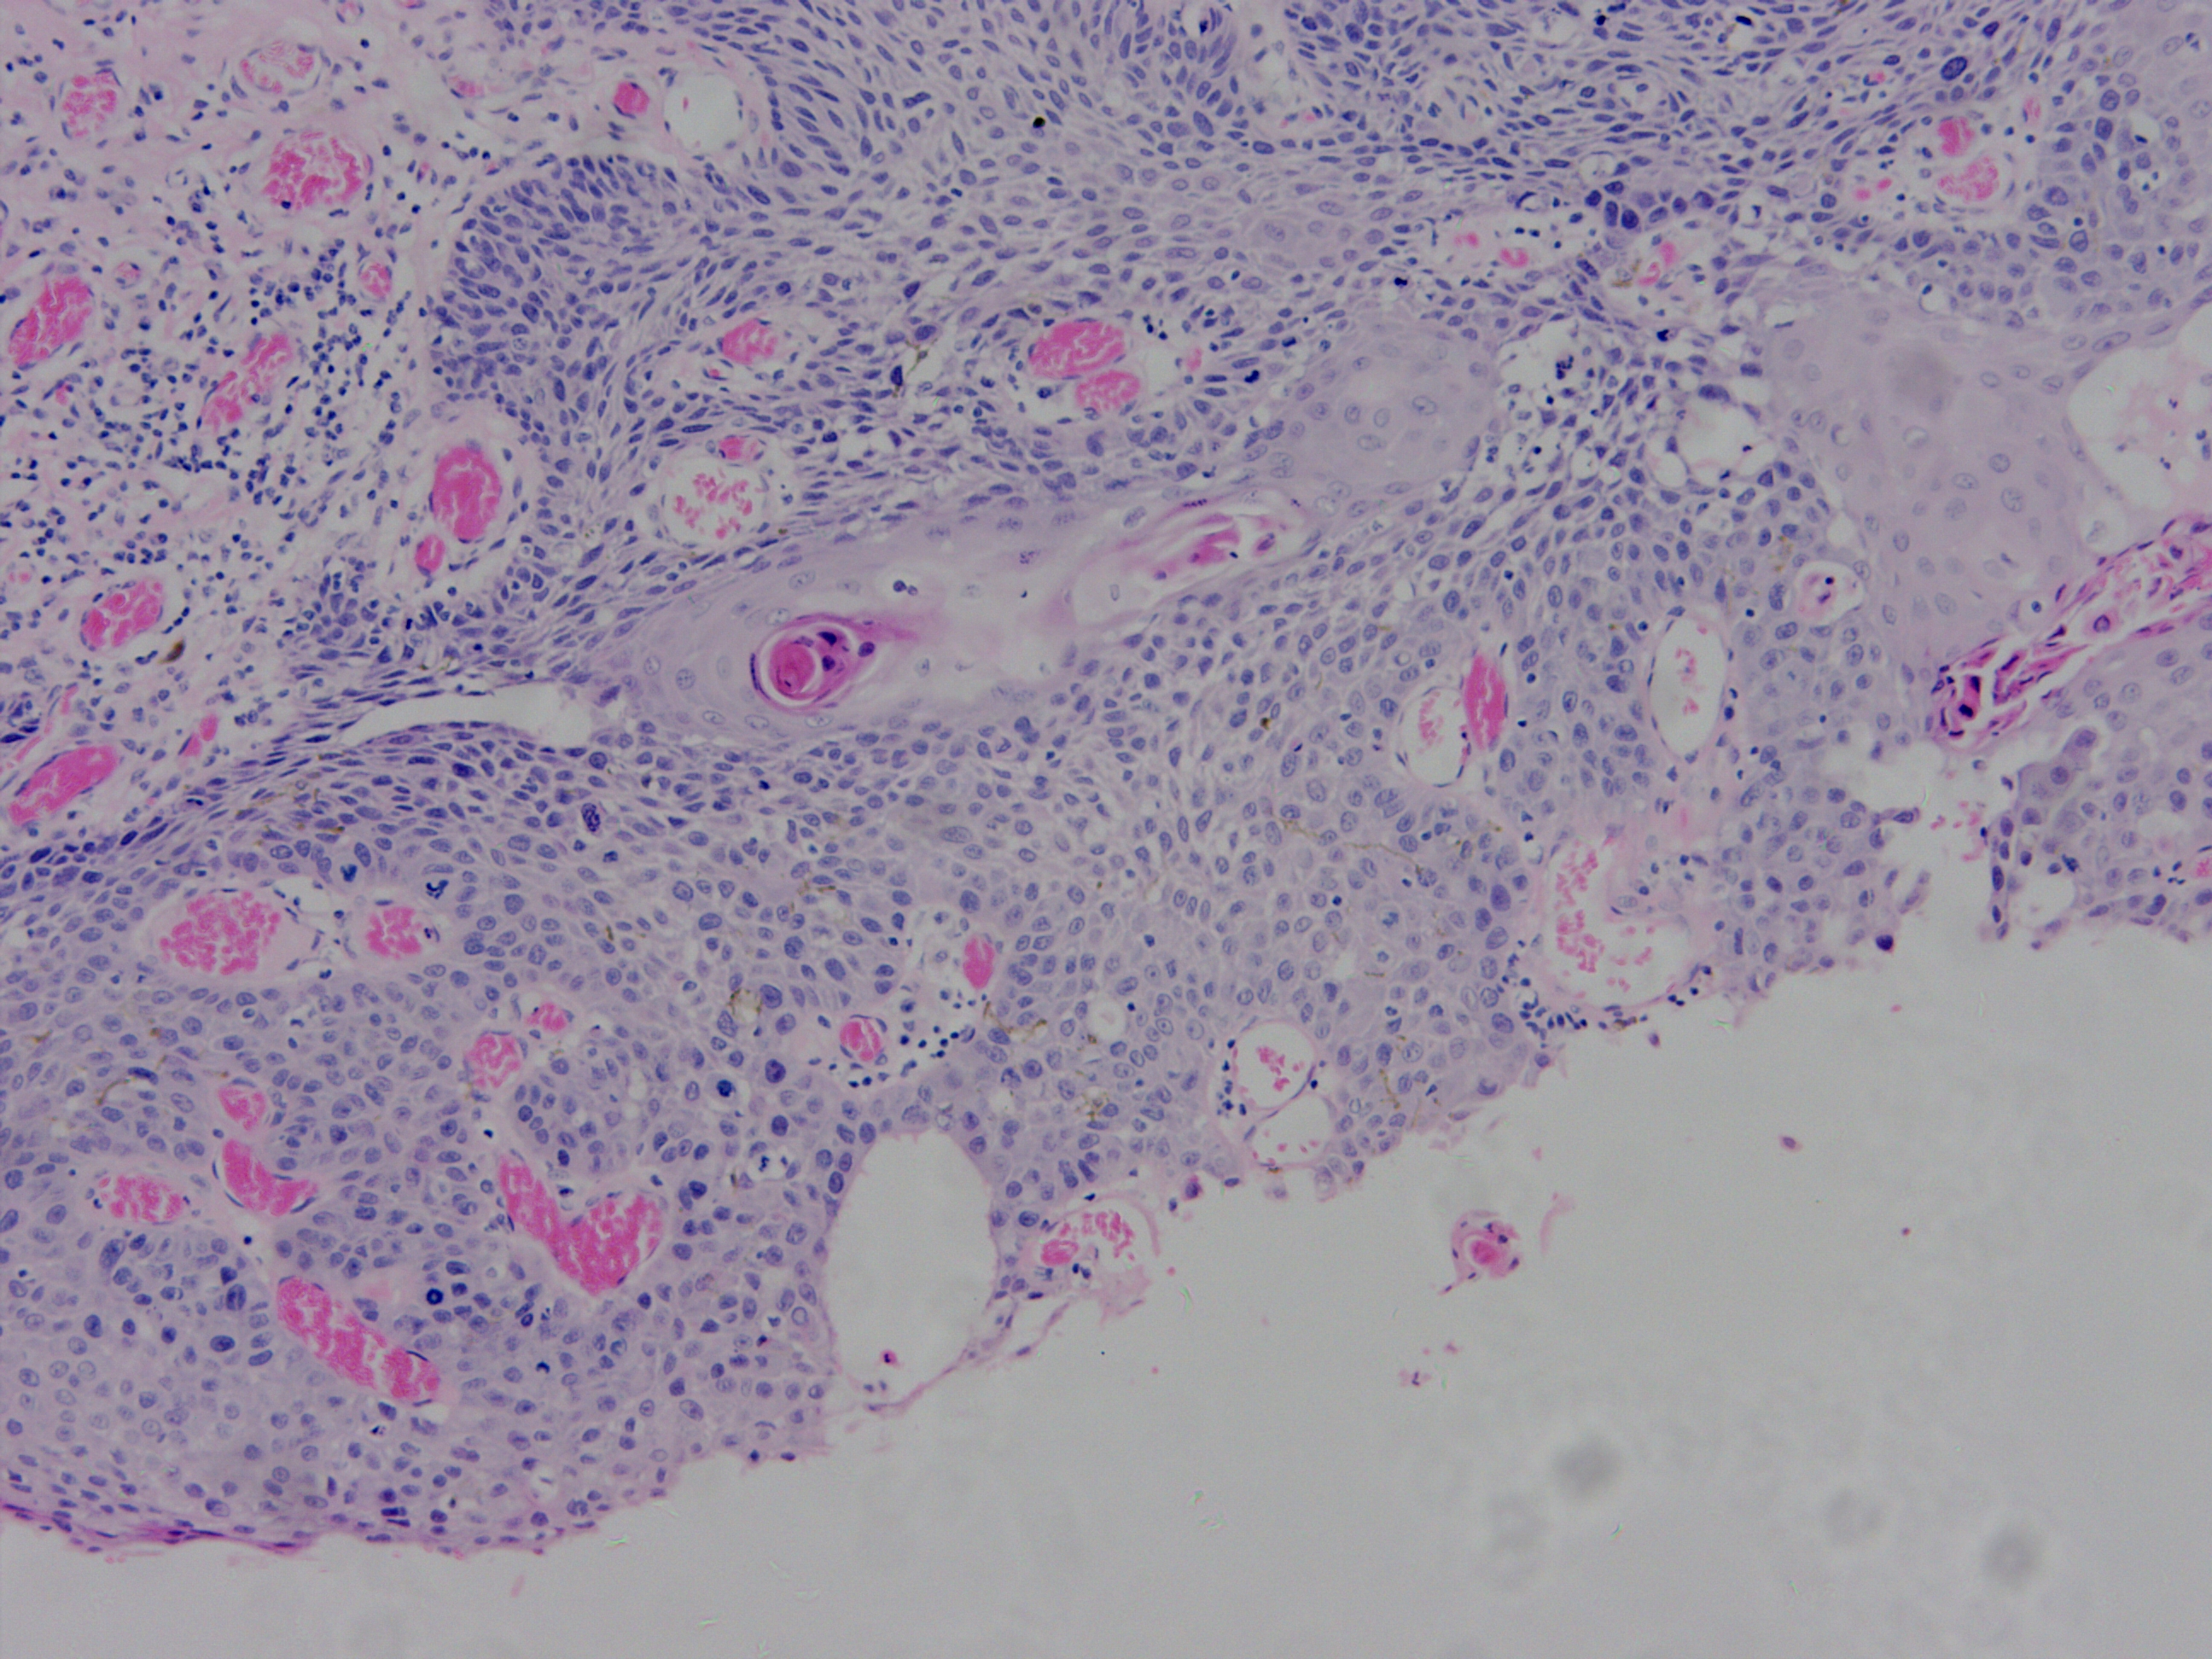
(H&E, total magnification 100×)
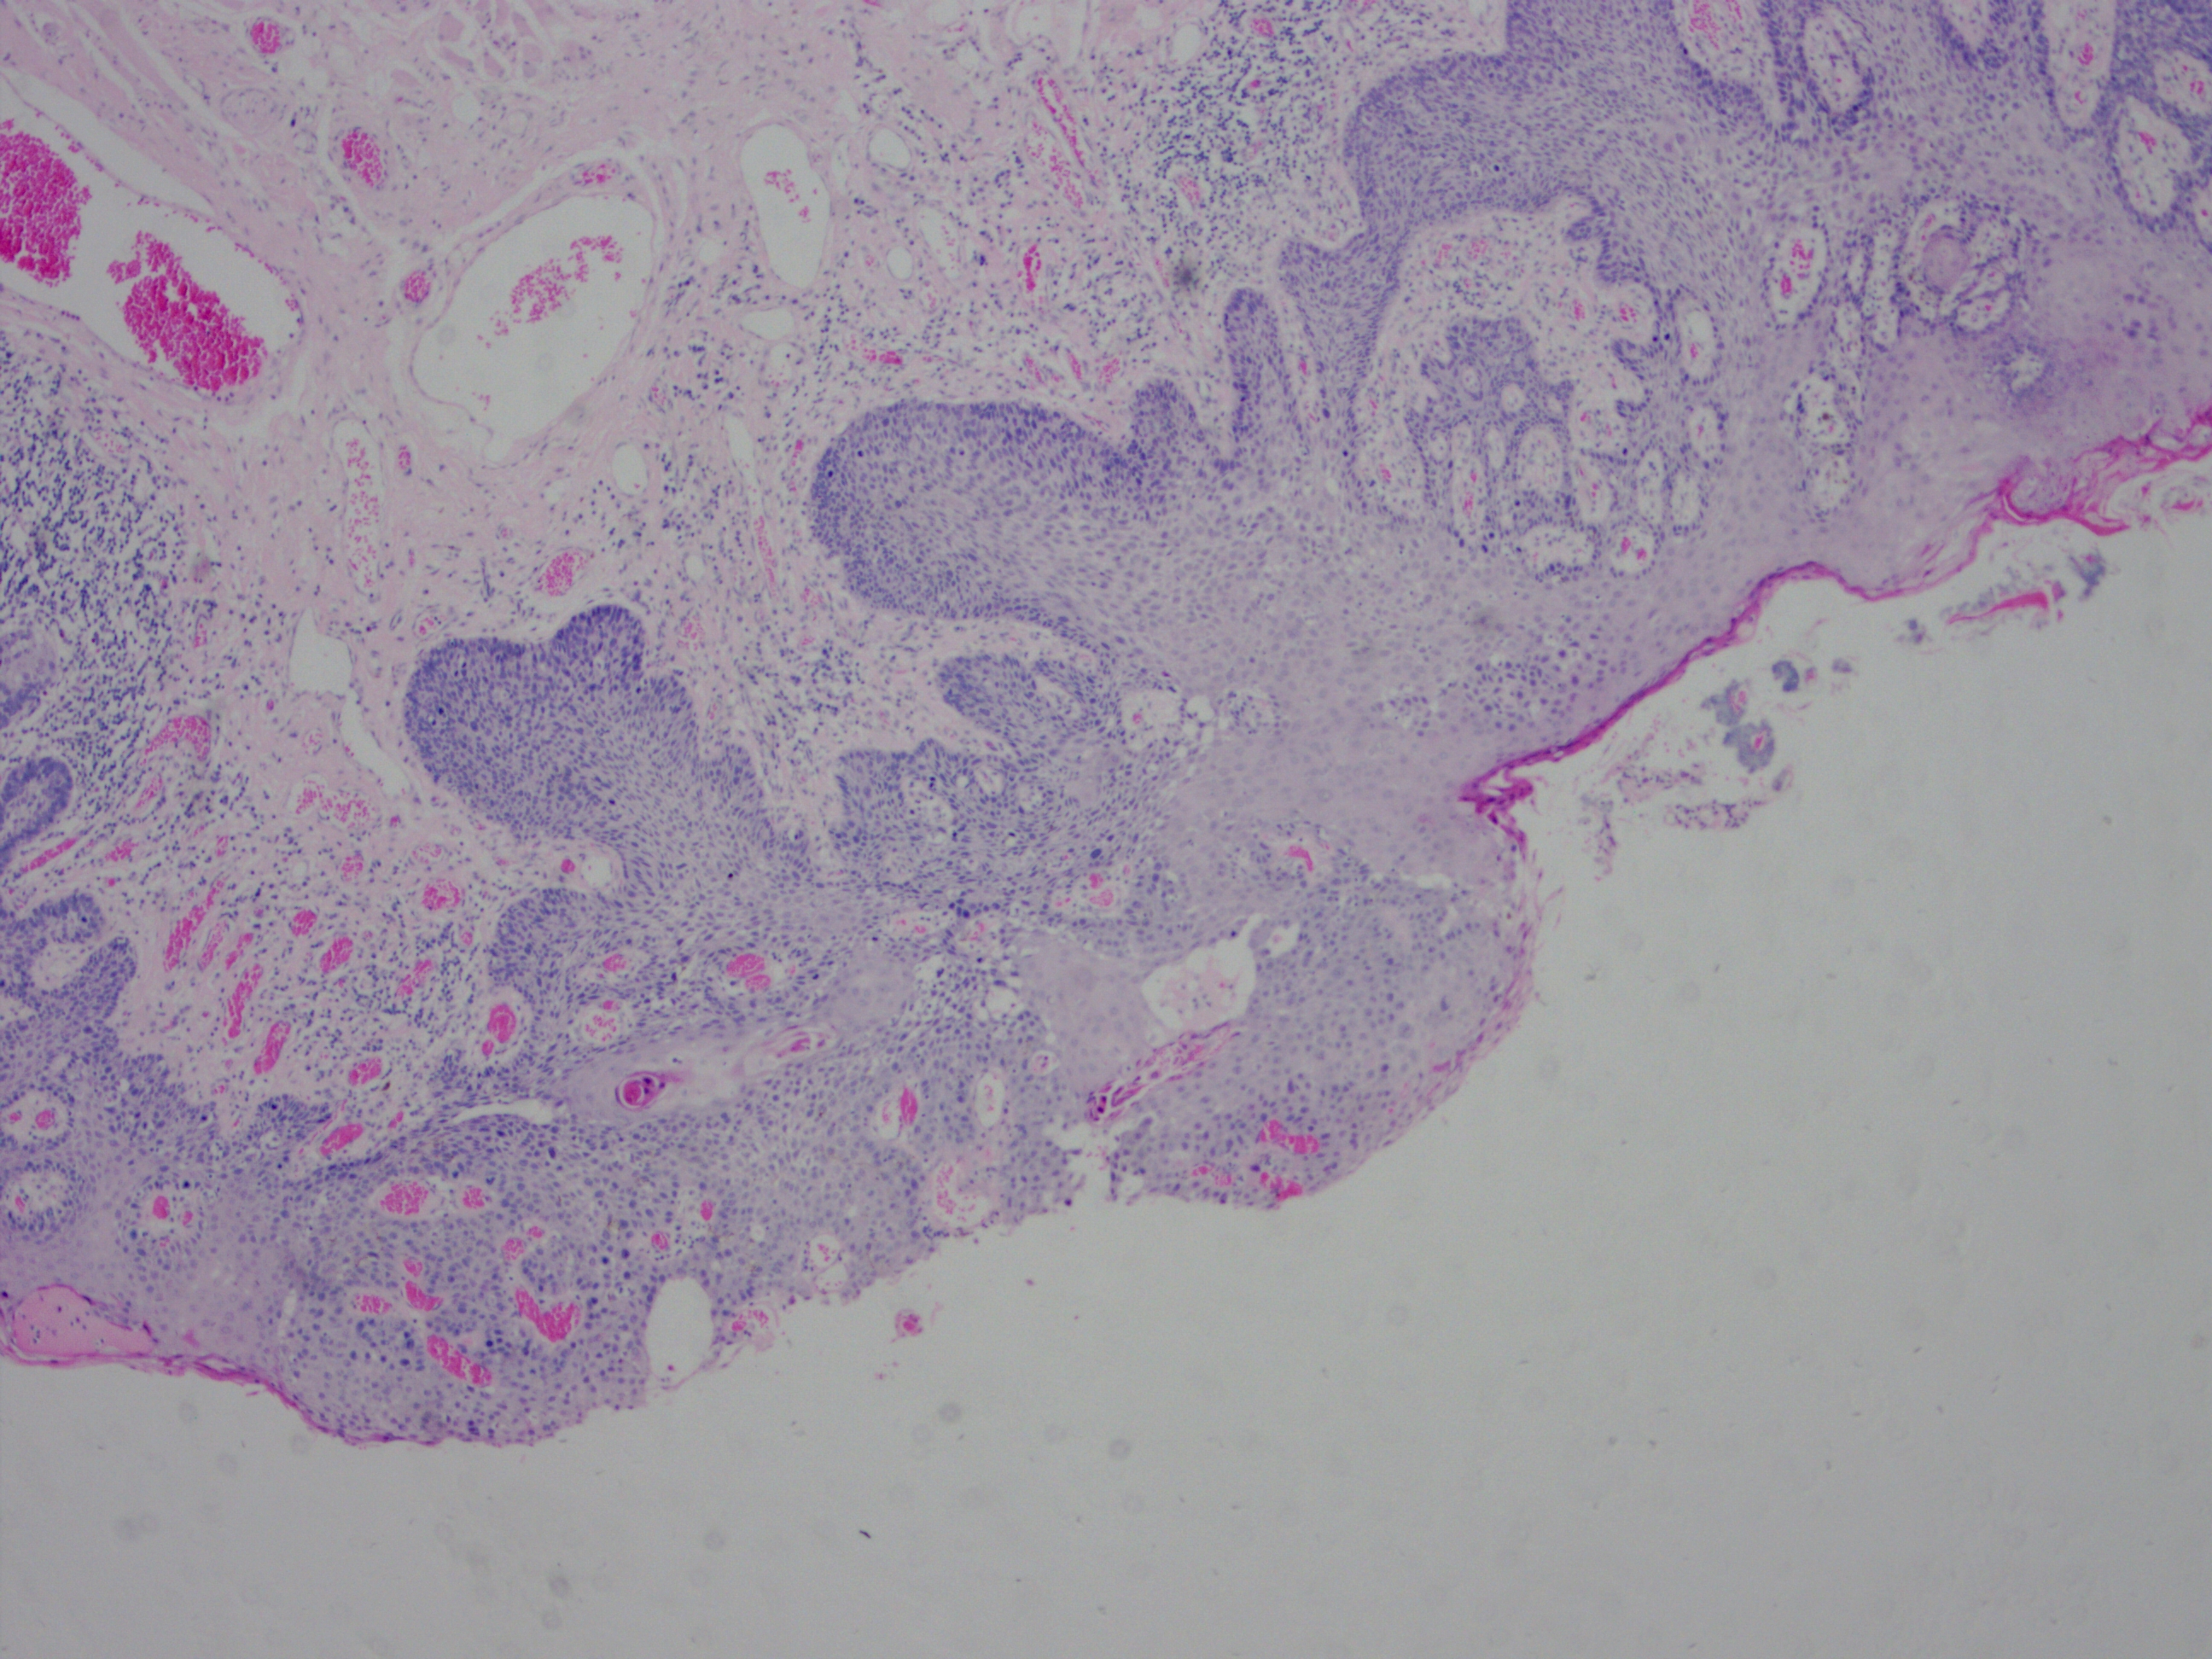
(H&E, total magnification 40×)
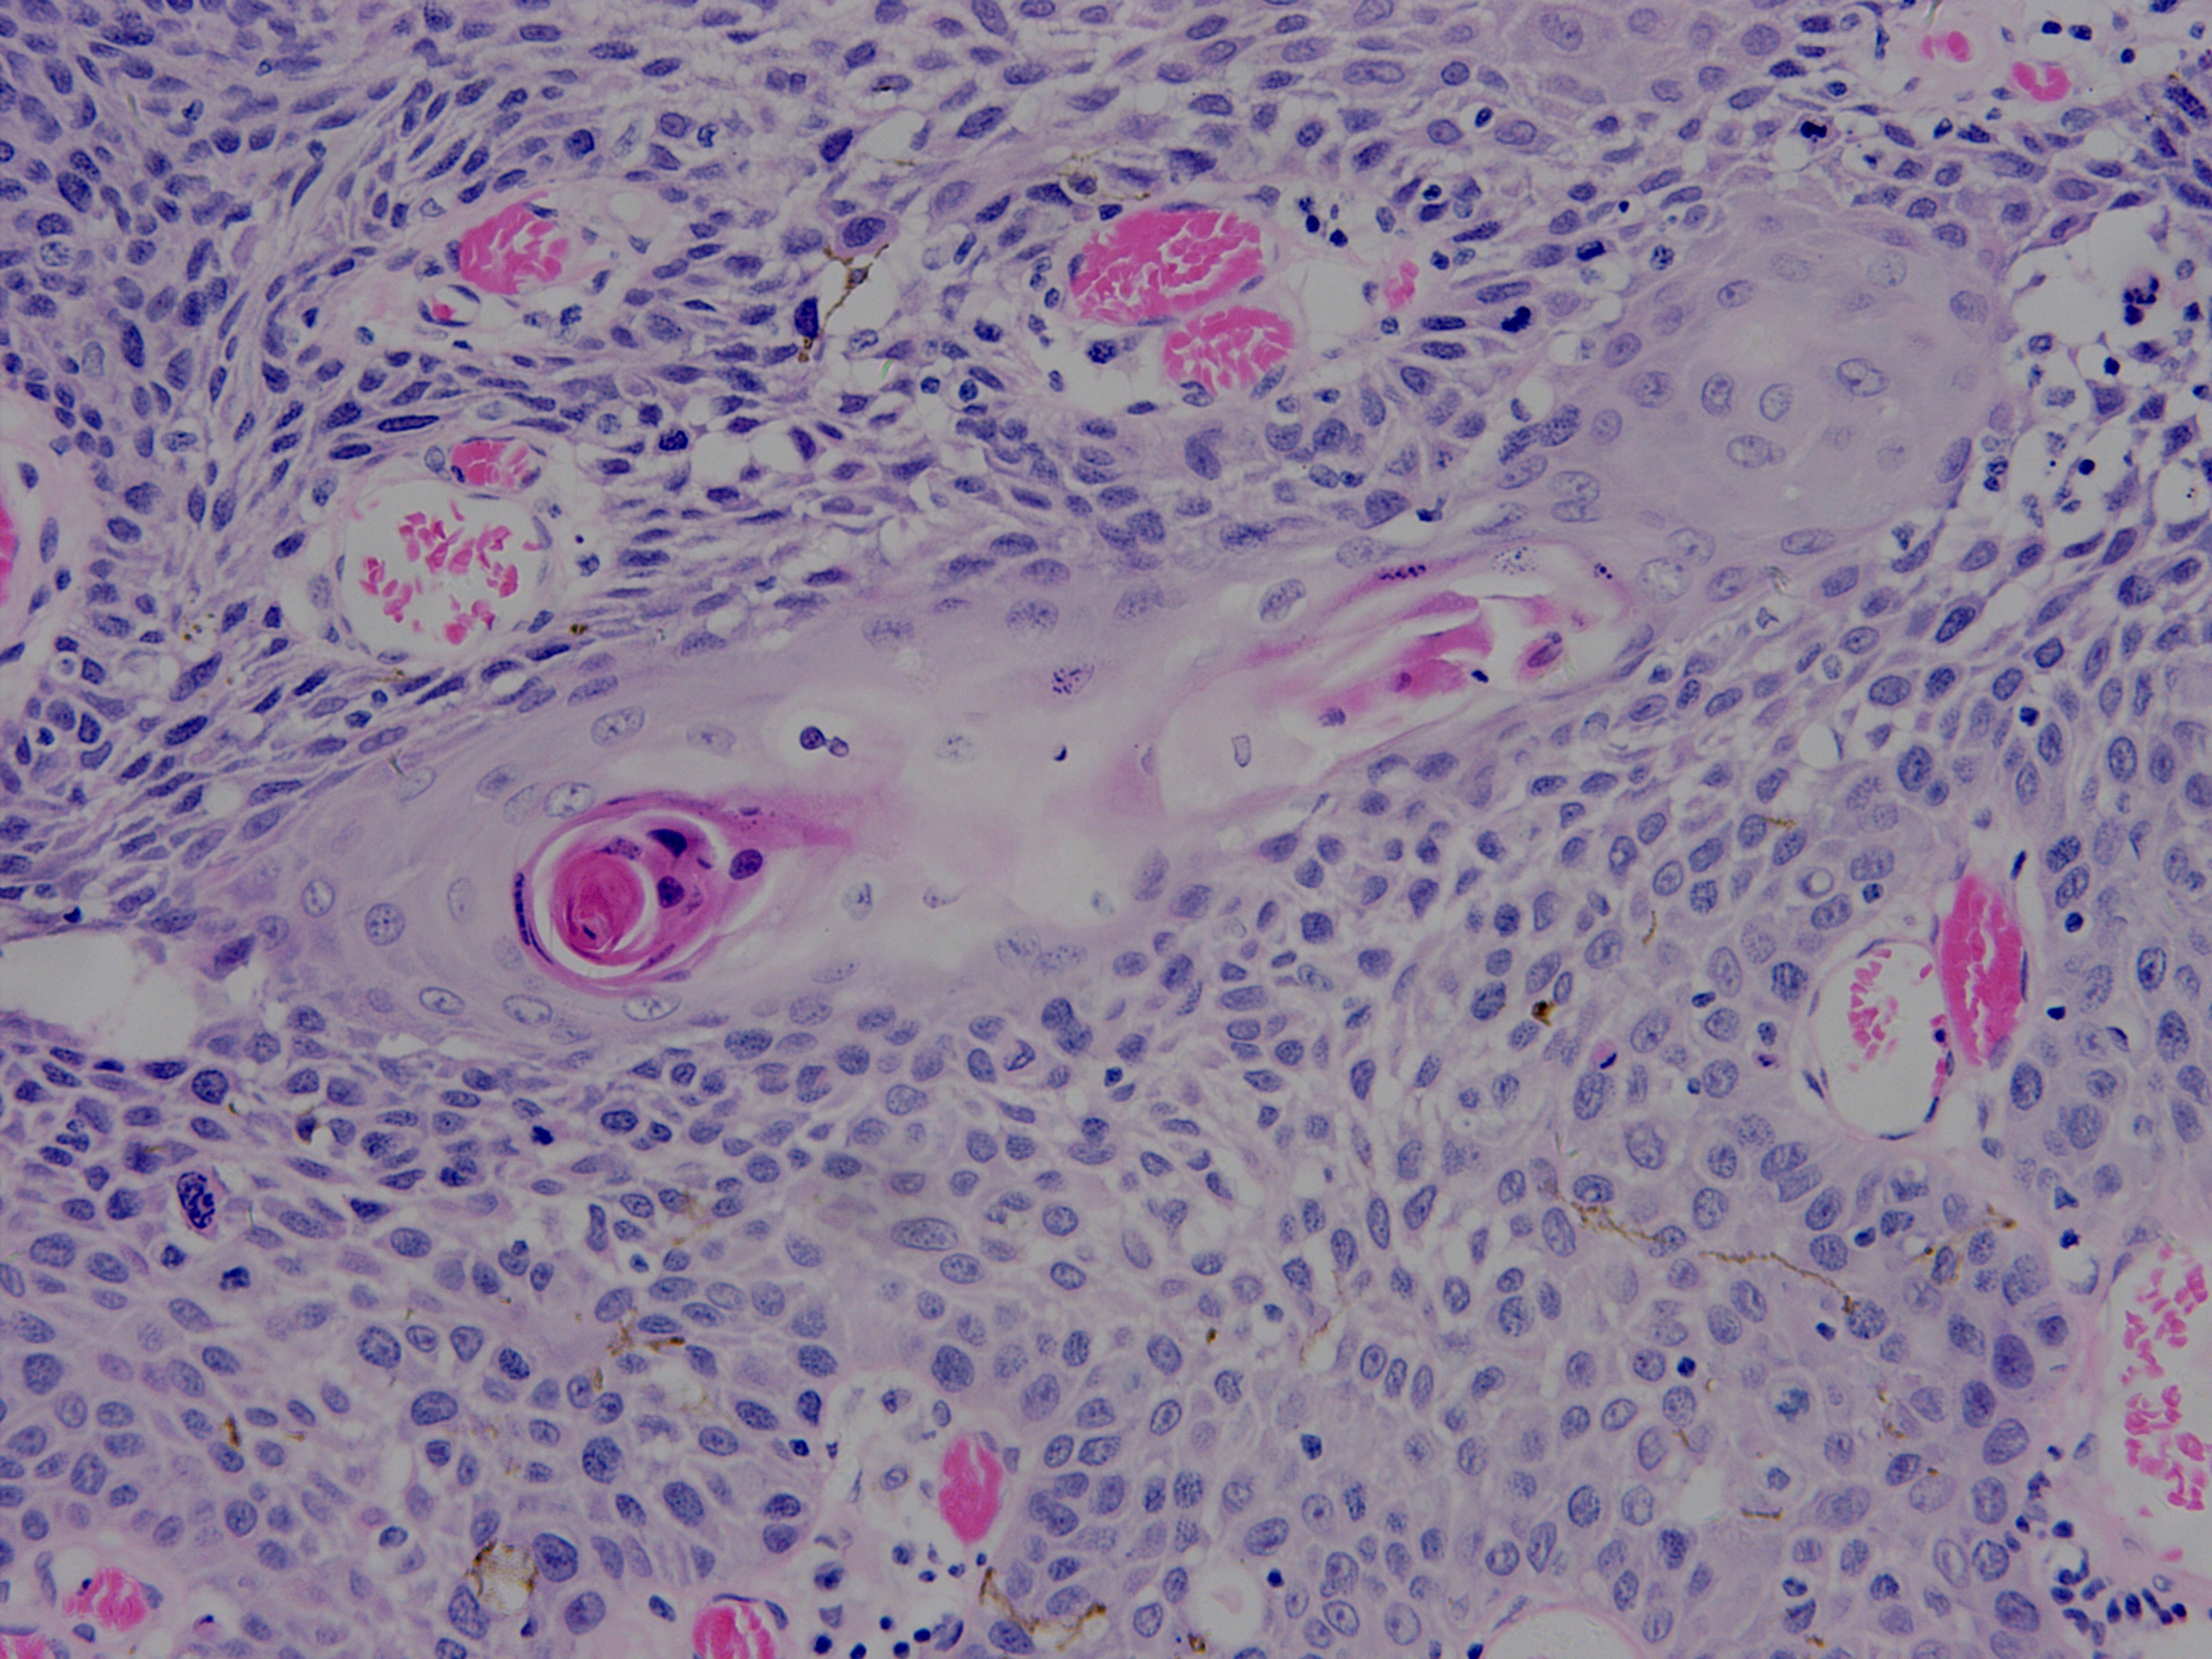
(H&E, total magnification 200×)
Formalin-fixed, paraffin-embedded tissue from the tongue, stained with H&E; three views of one area from the tumor.
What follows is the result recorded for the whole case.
The recorded diagnosis is squamous cell carcinoma, moderately differentiated.